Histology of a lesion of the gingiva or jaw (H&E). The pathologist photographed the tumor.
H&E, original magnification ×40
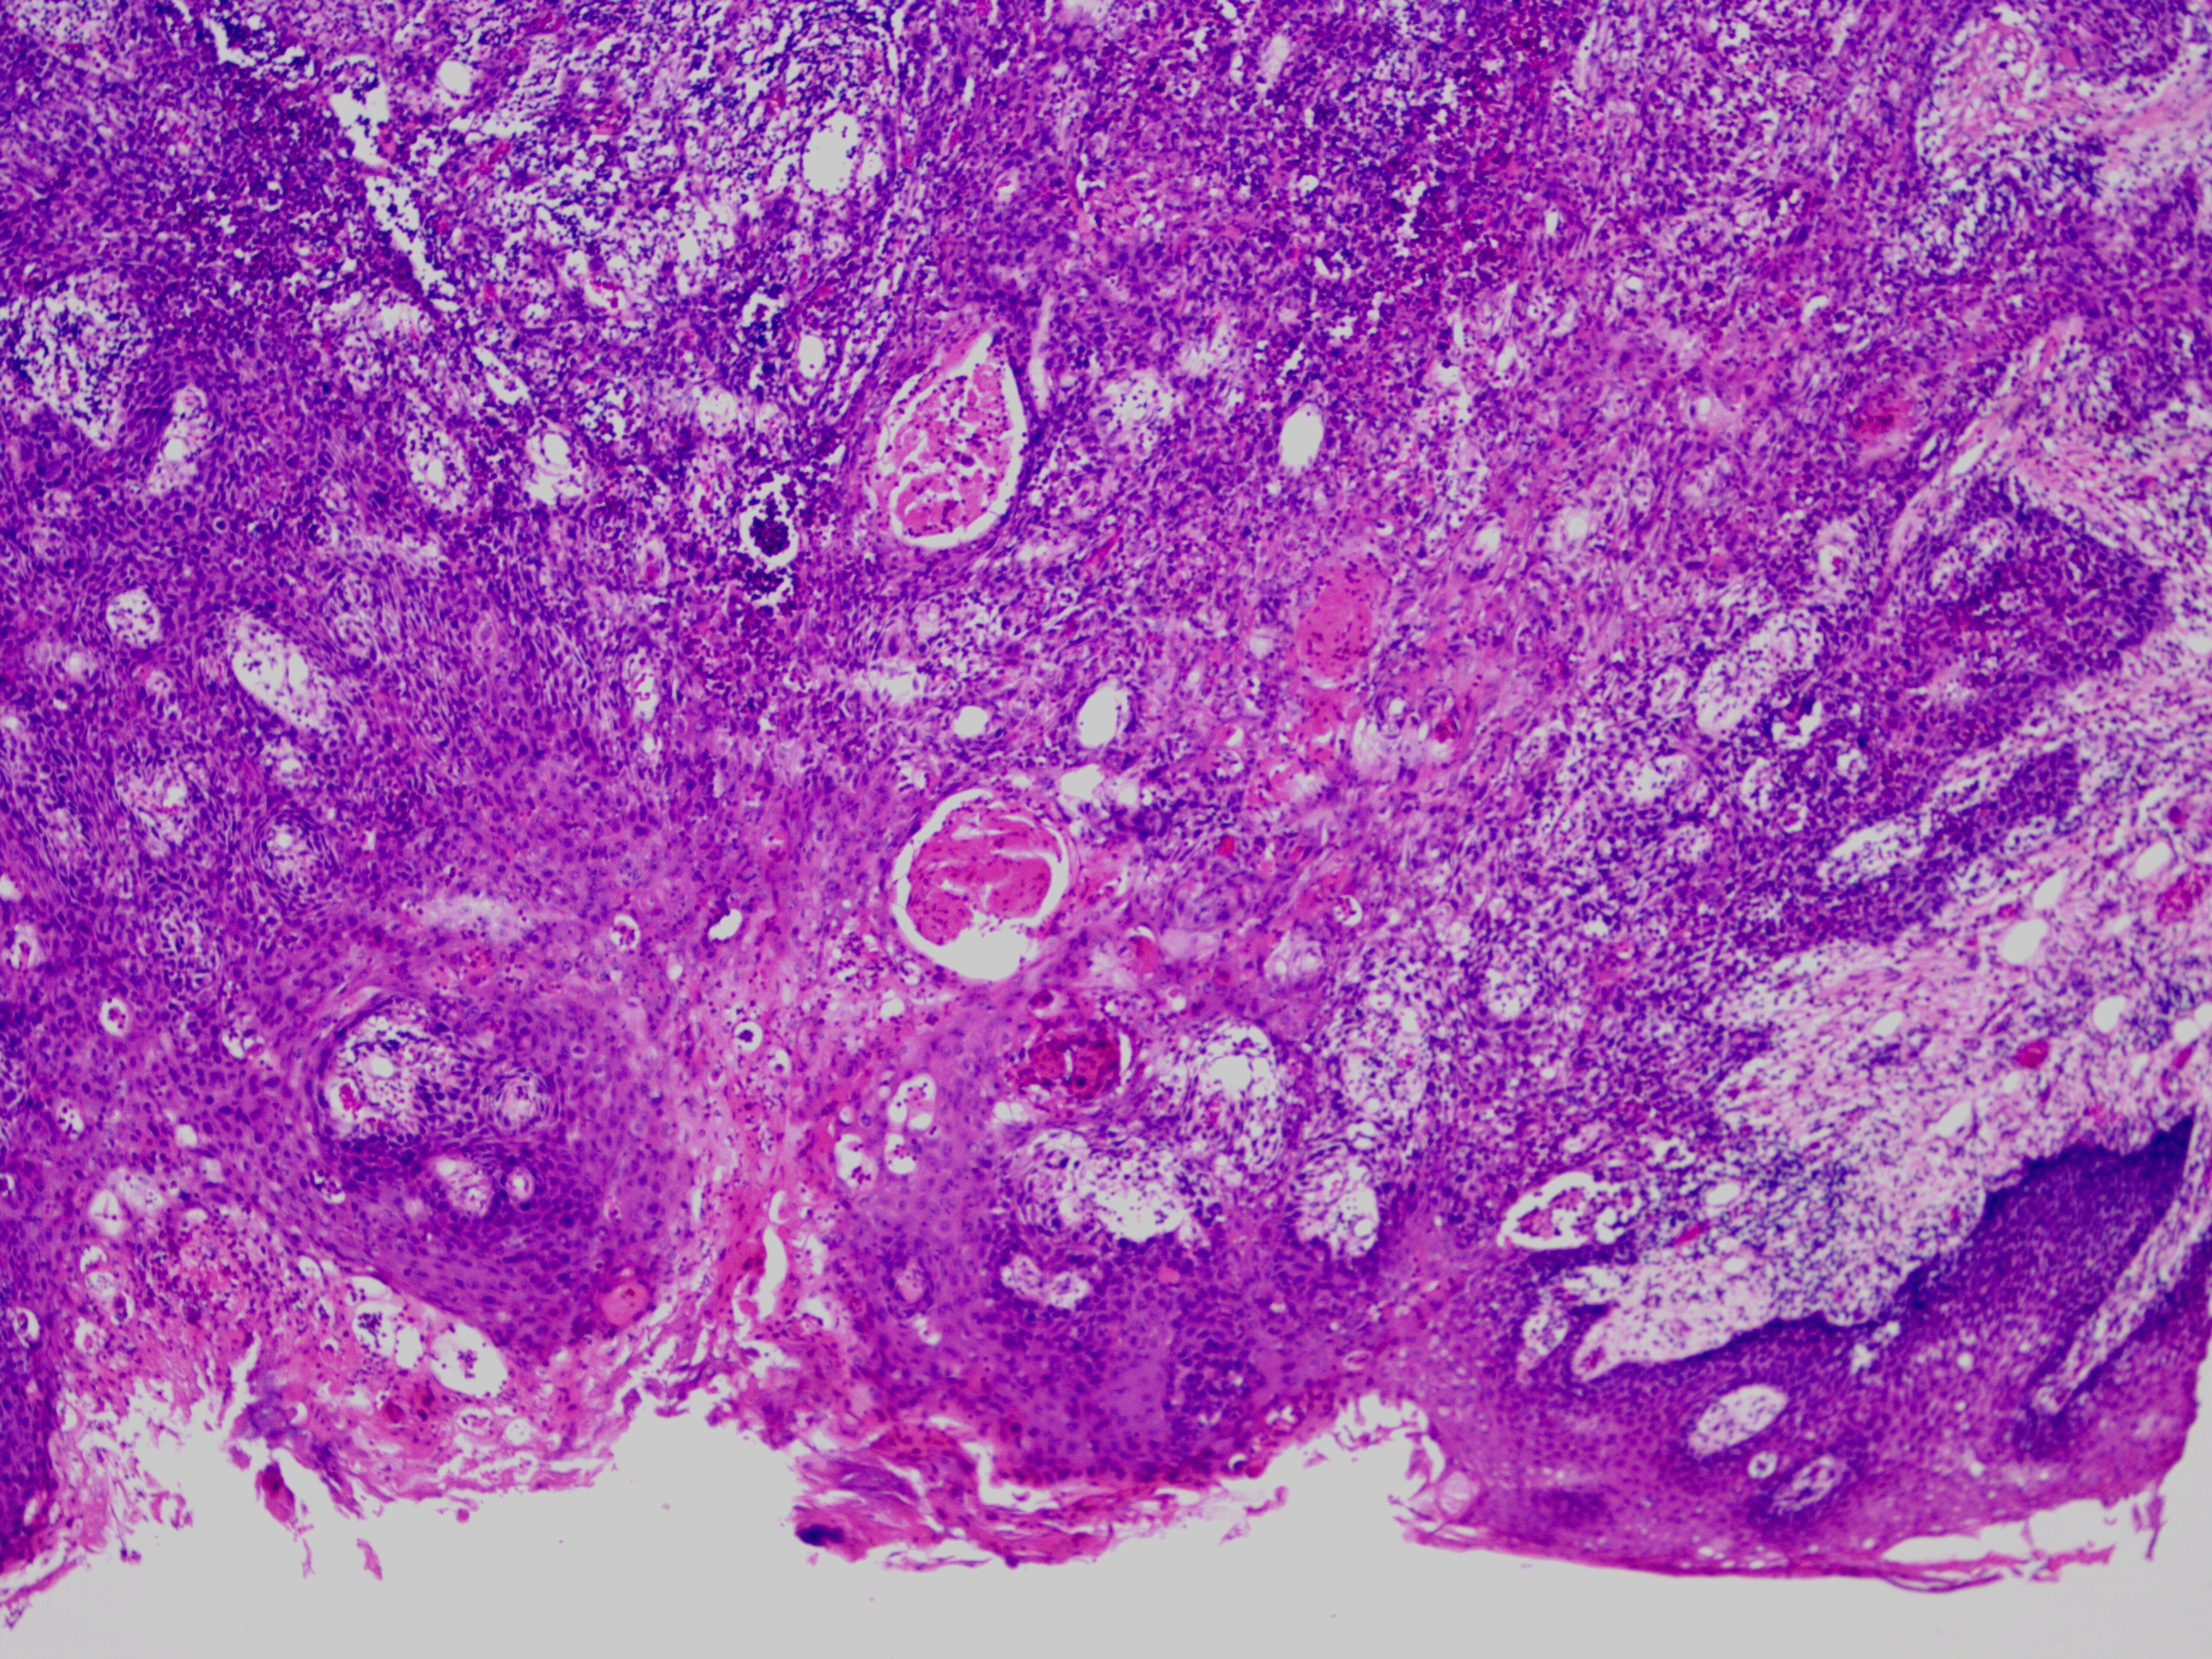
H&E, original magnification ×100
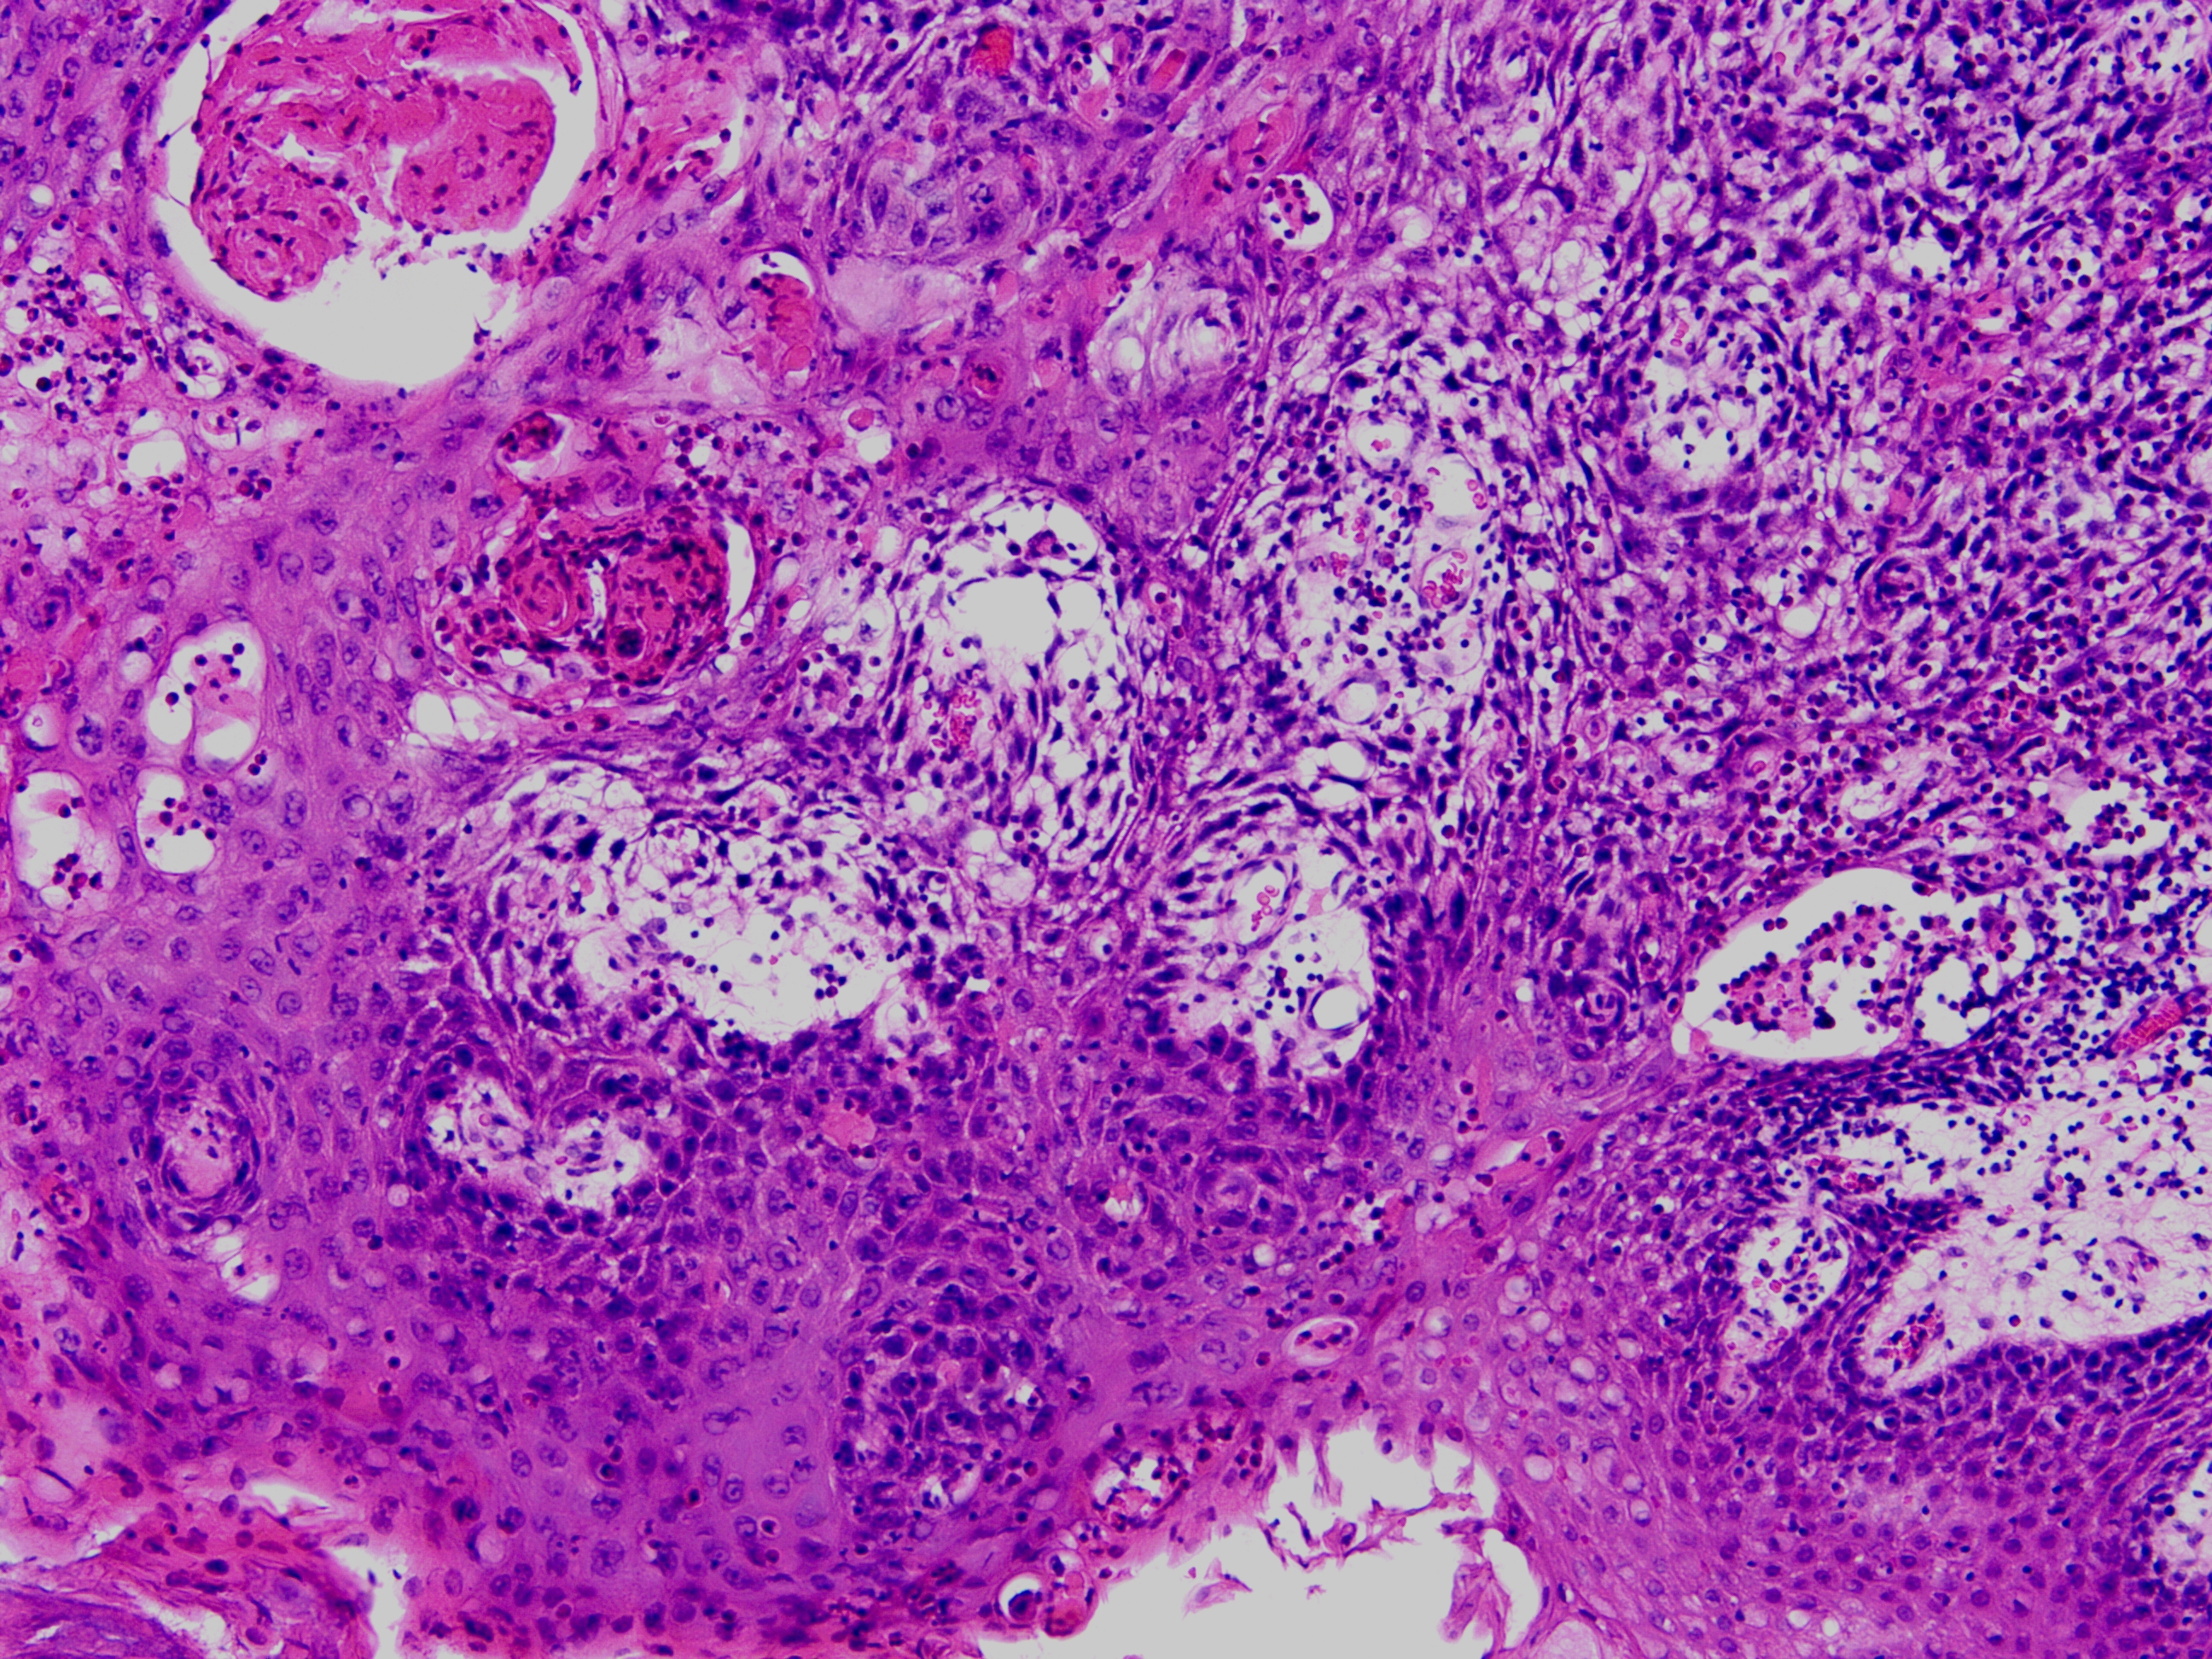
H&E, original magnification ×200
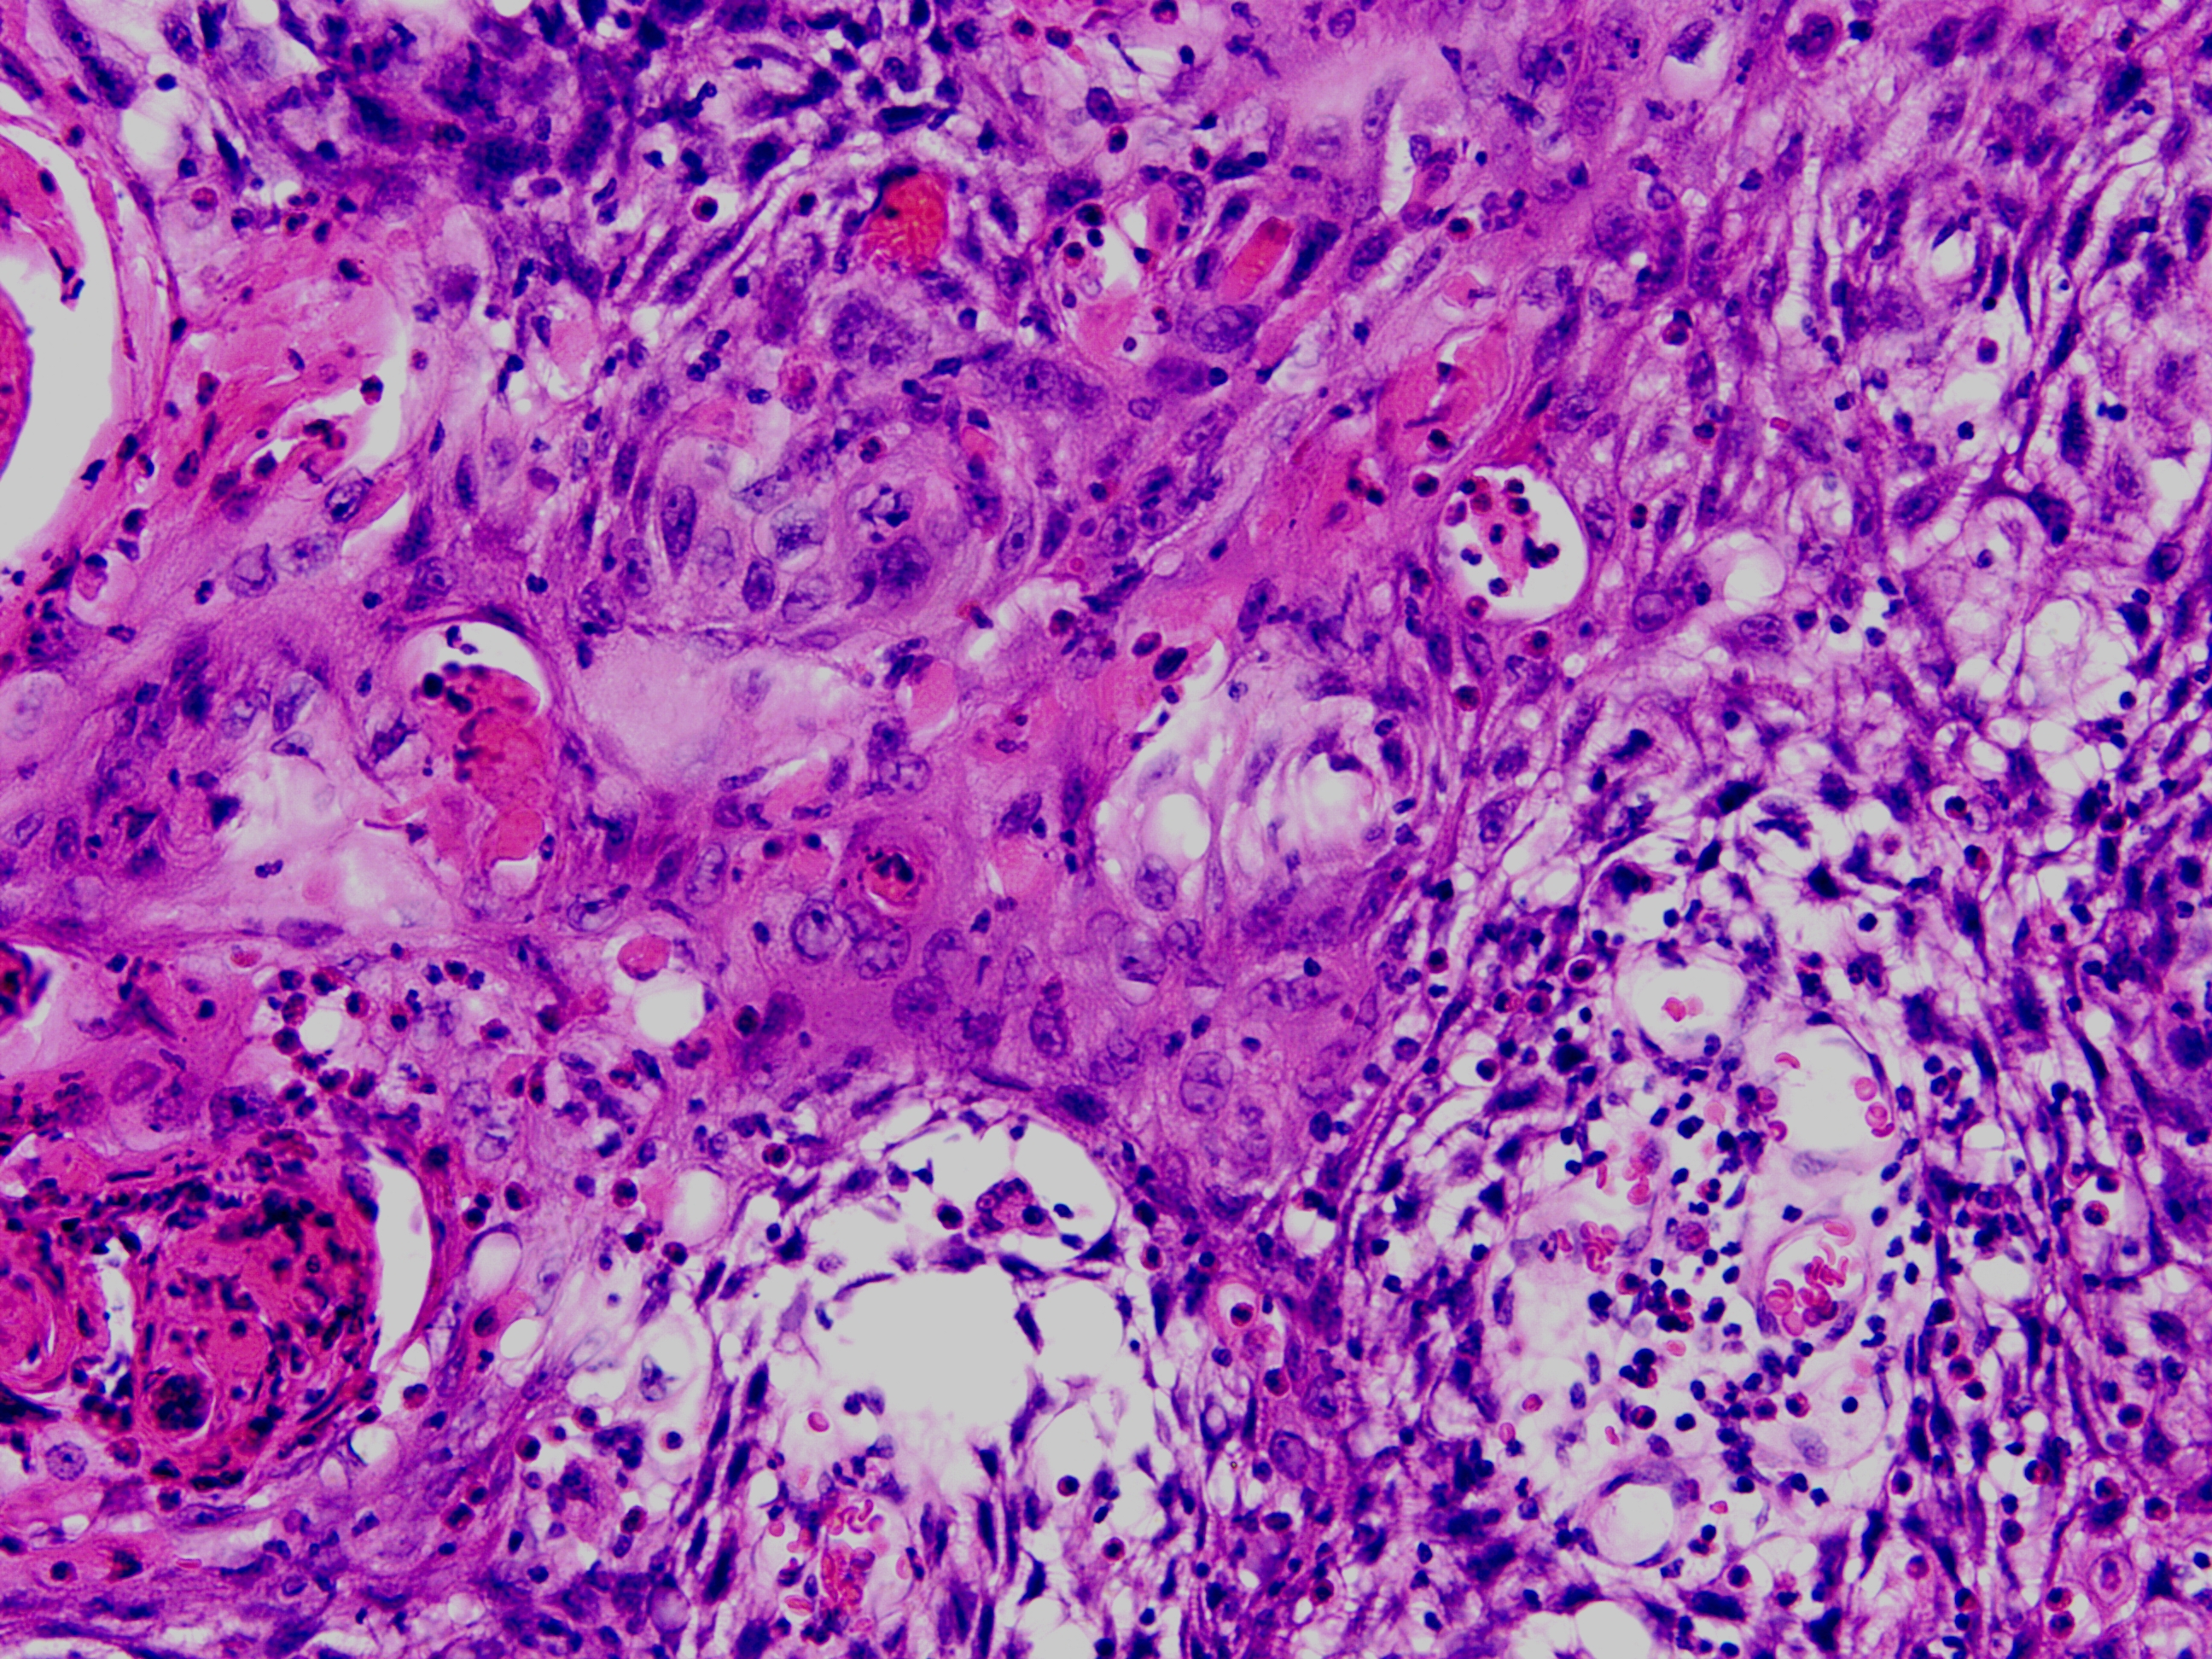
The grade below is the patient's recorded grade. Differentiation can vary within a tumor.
The tumor was diagnosed as moderately differentiated squamous cell carcinoma (G2).